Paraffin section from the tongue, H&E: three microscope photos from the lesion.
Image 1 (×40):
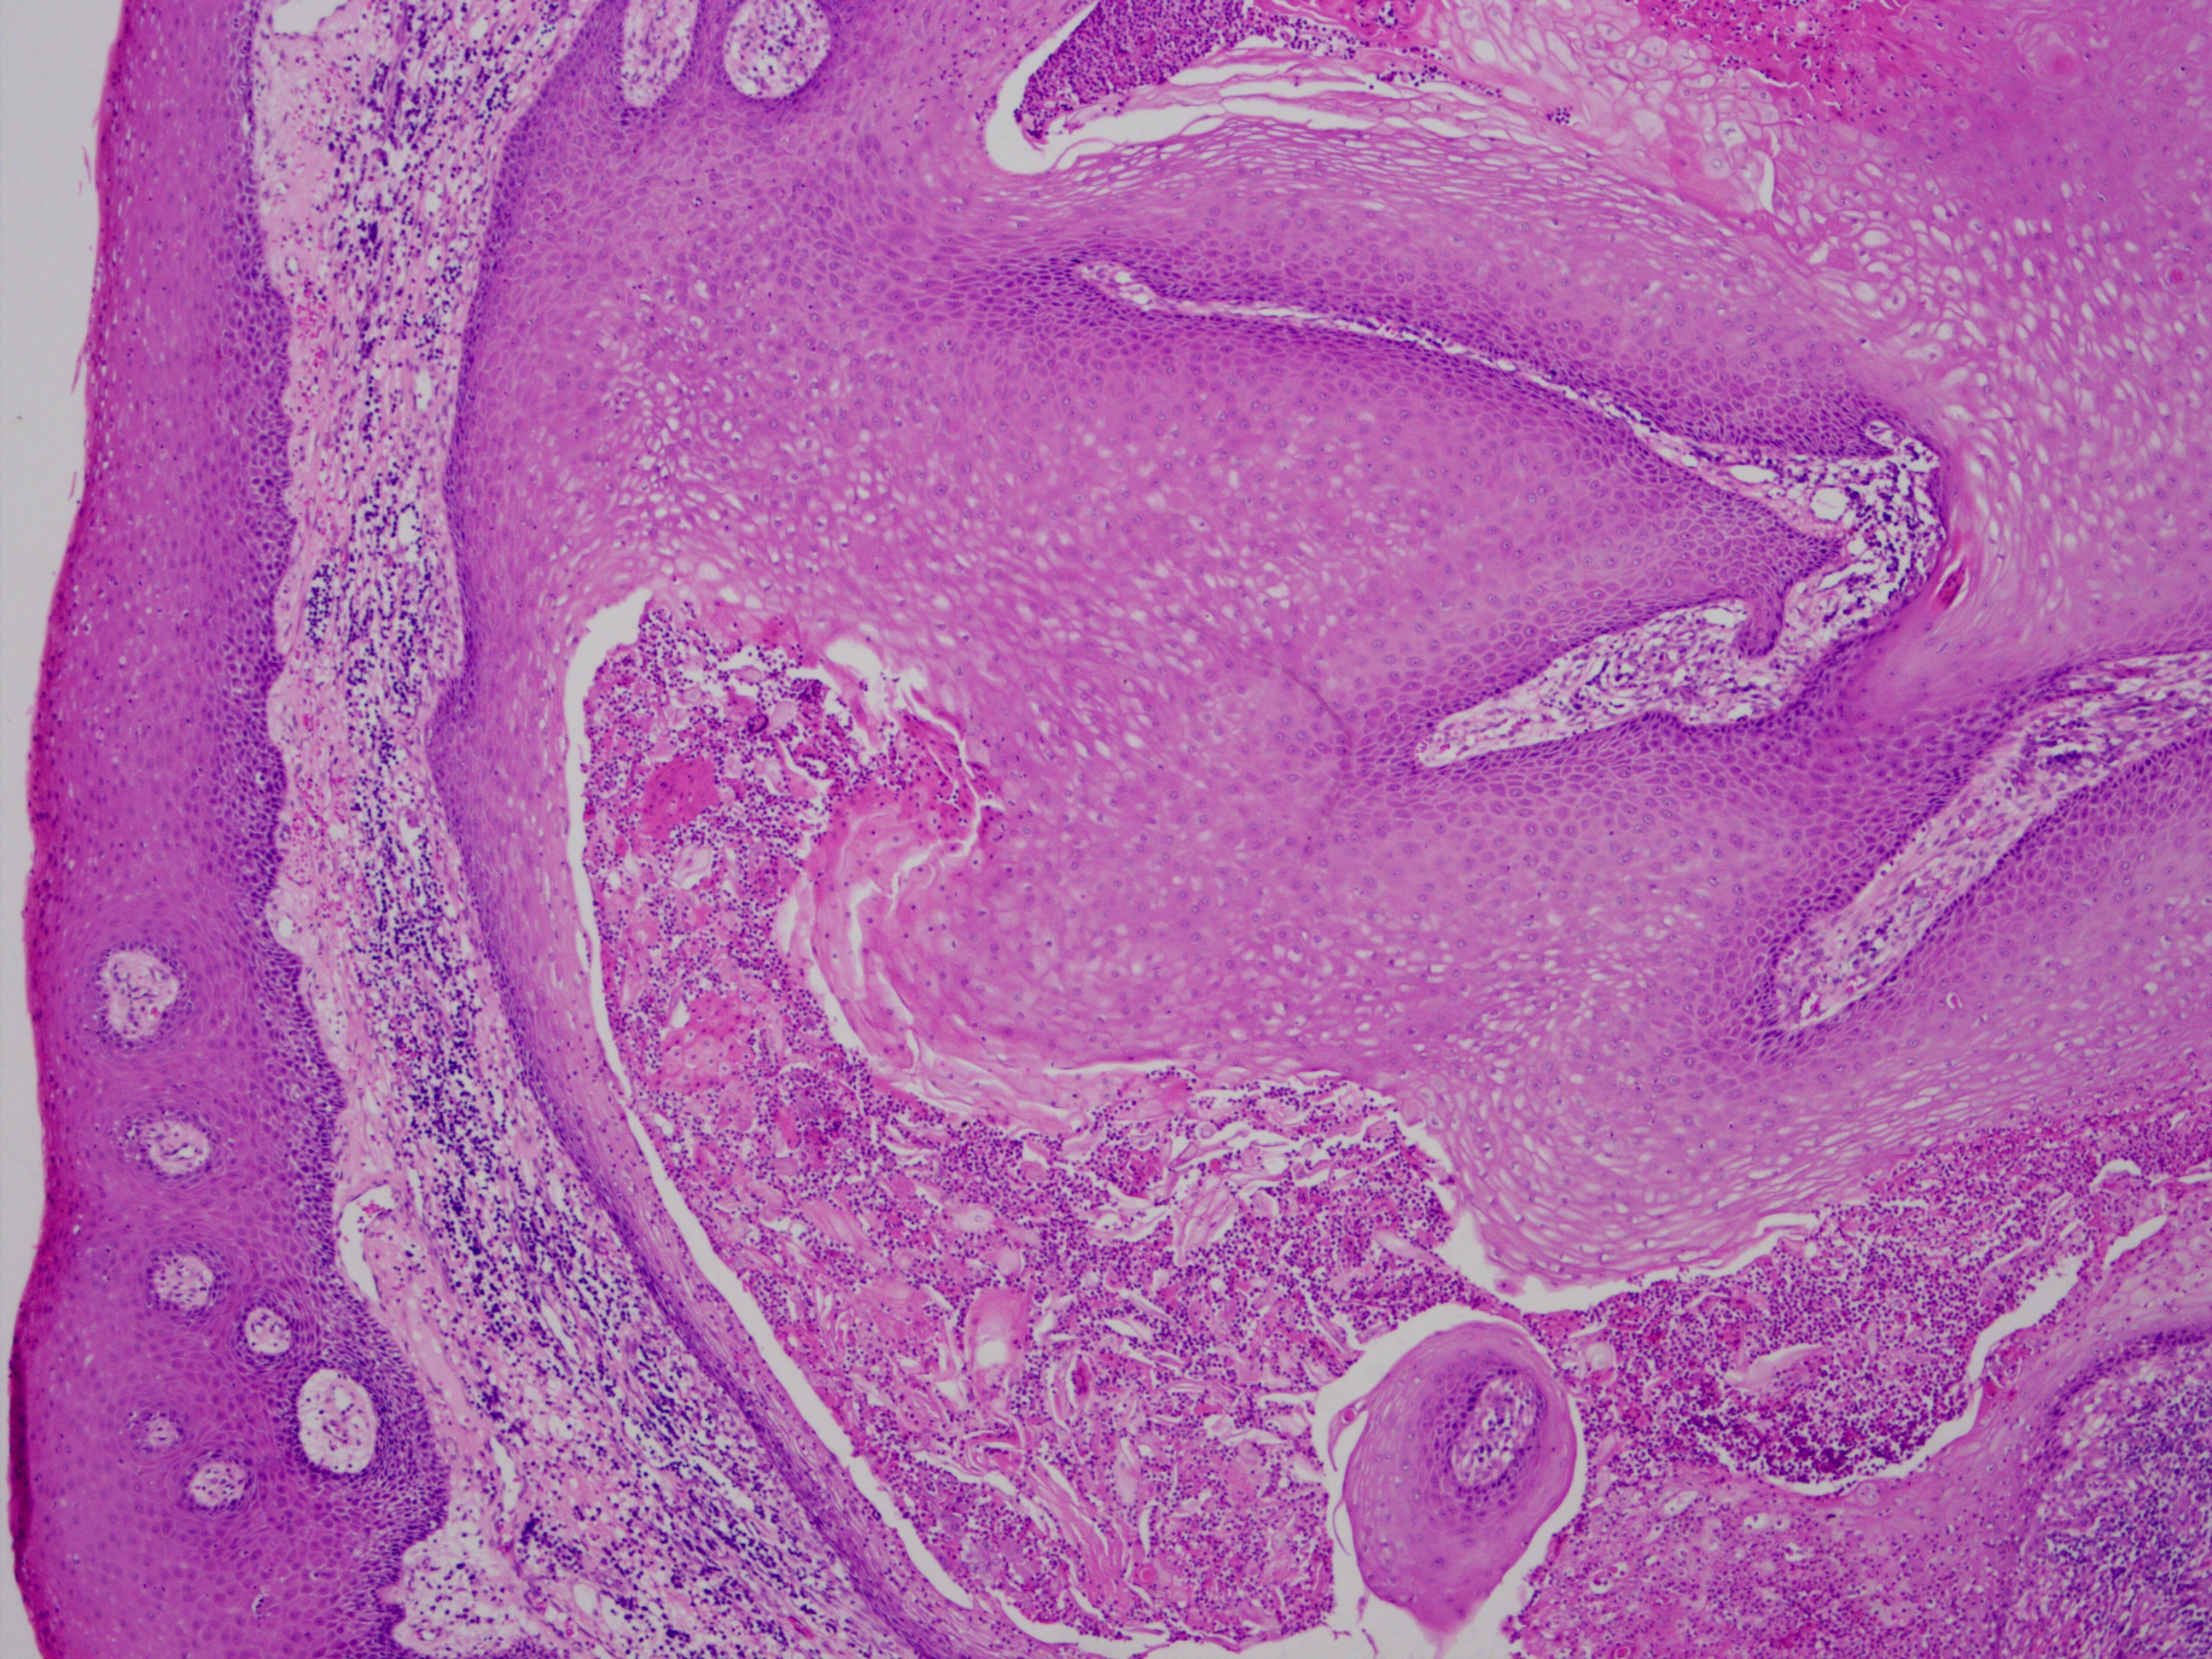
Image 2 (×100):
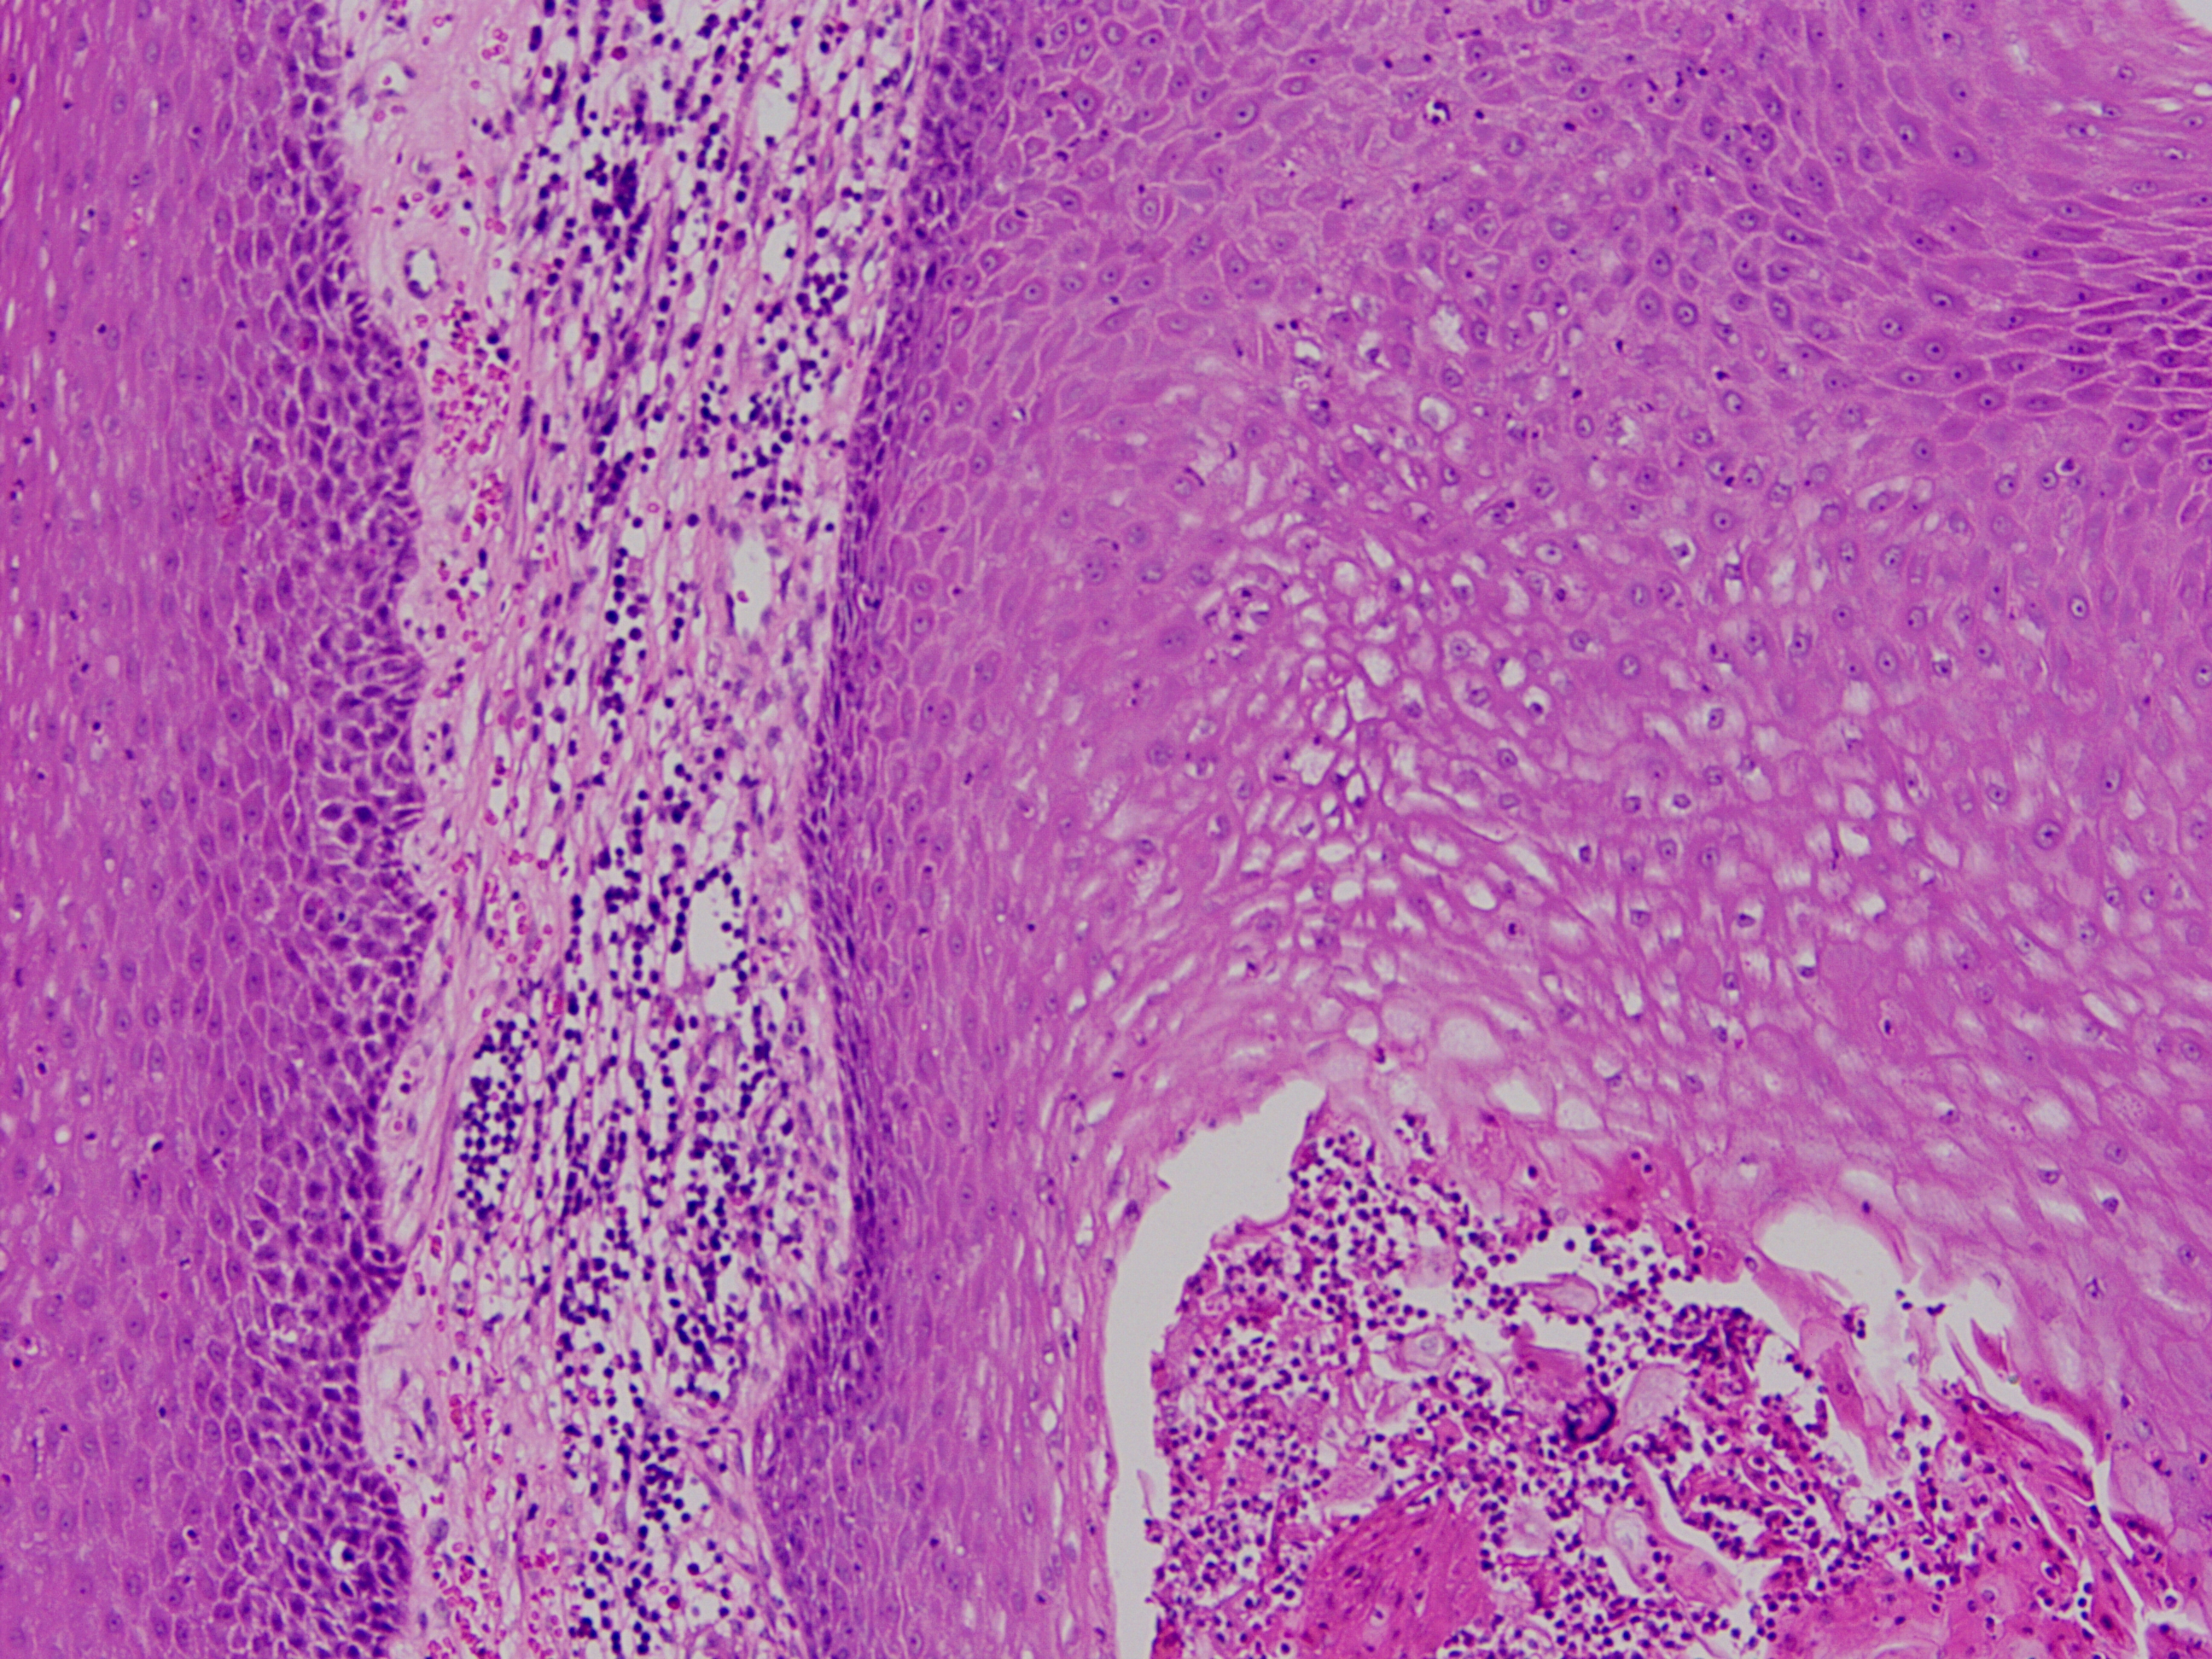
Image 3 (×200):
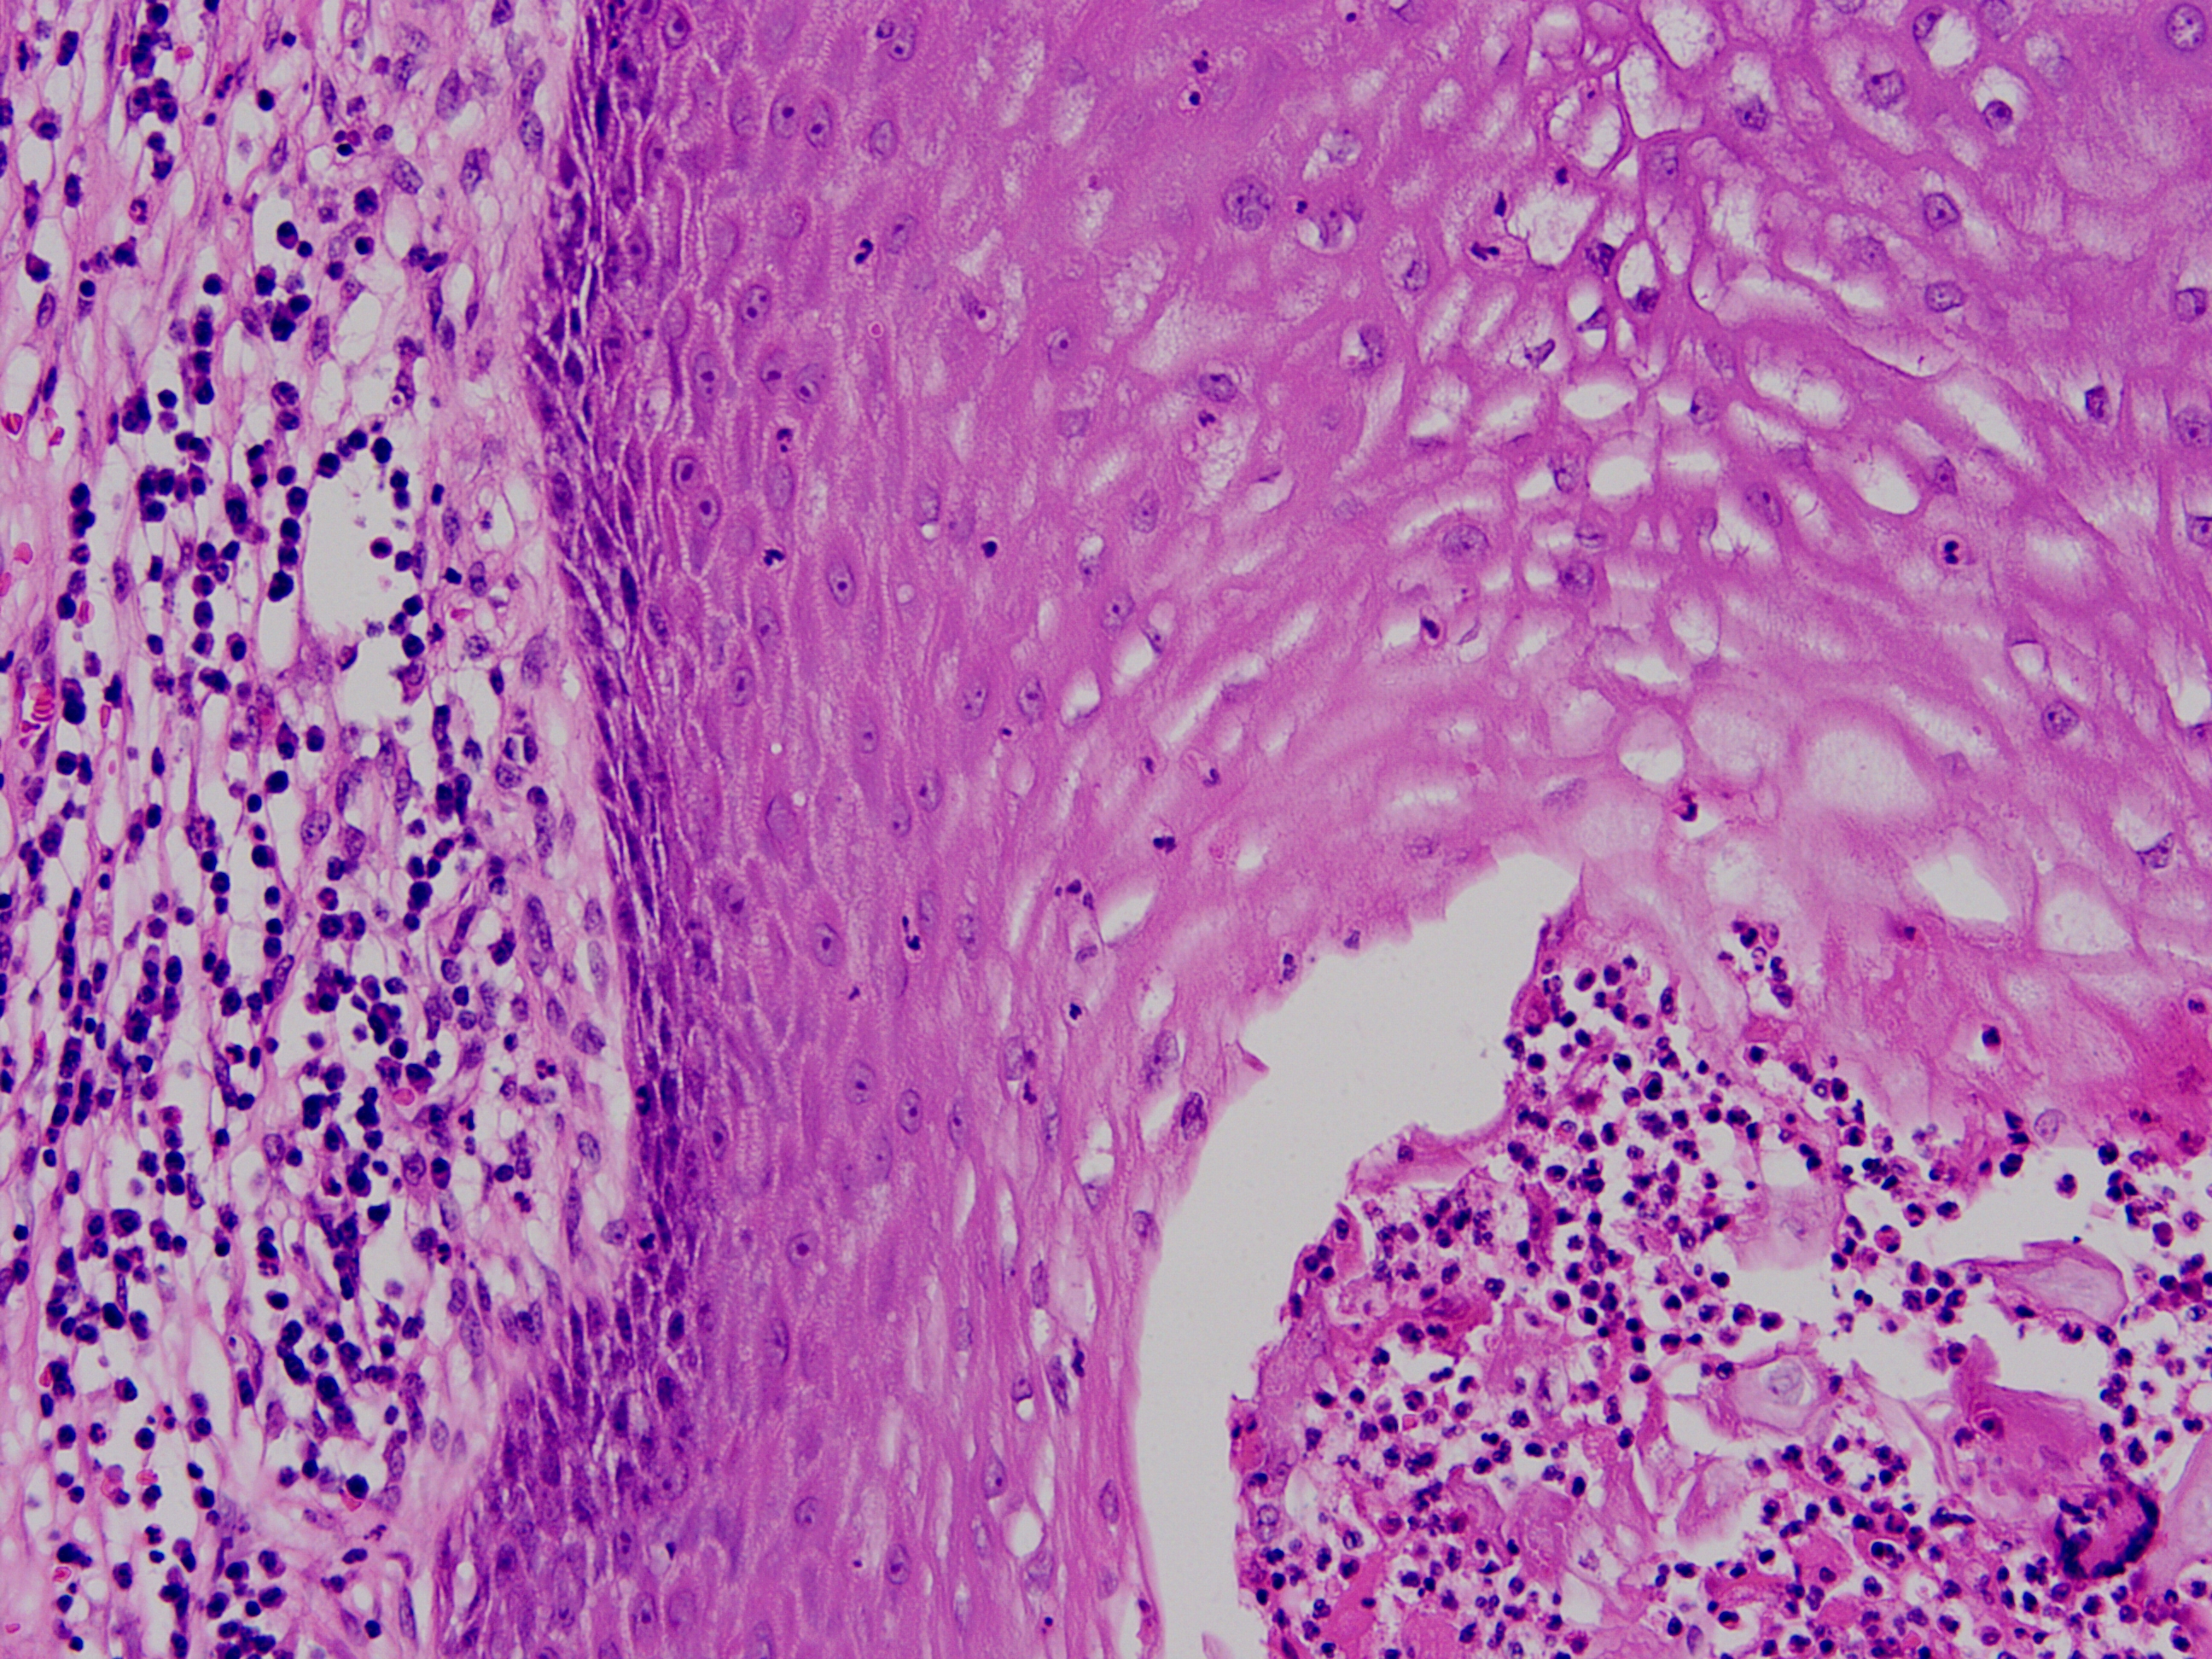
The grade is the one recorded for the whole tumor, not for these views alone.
Pathology gave a diagnosis of well differentiated squamous cell carcinoma of the tongue.